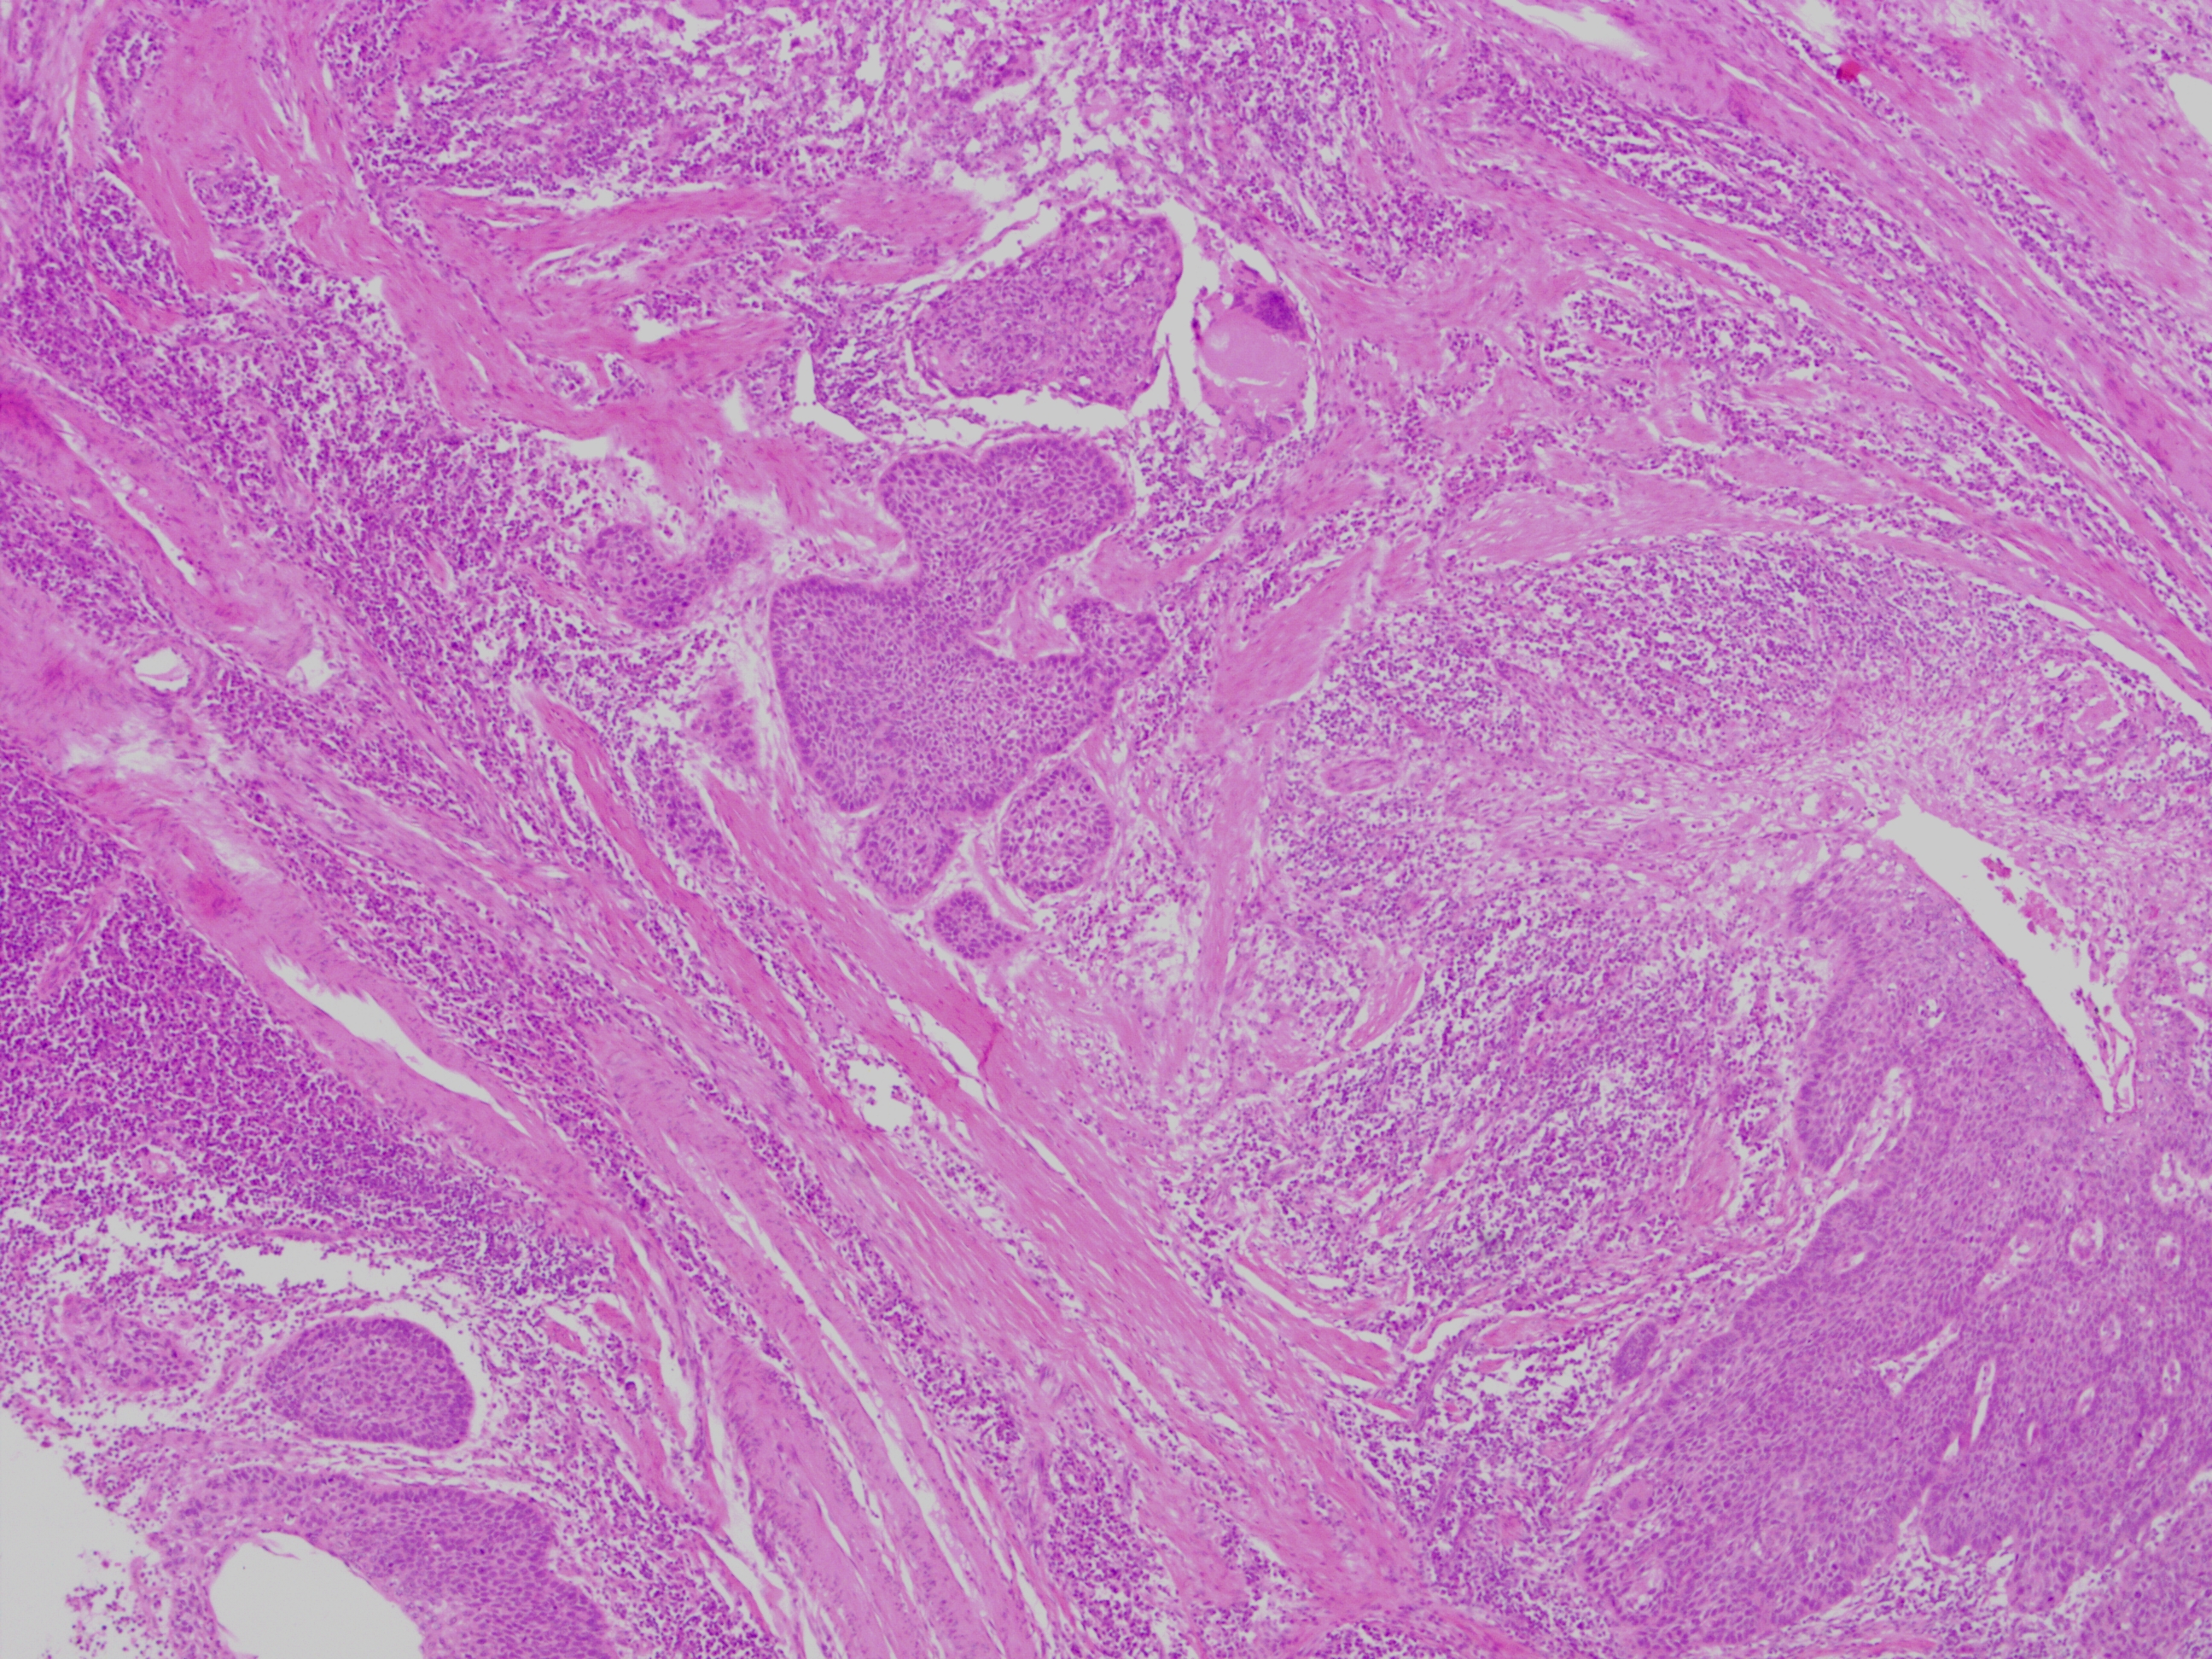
(H&E, original magnification x40)
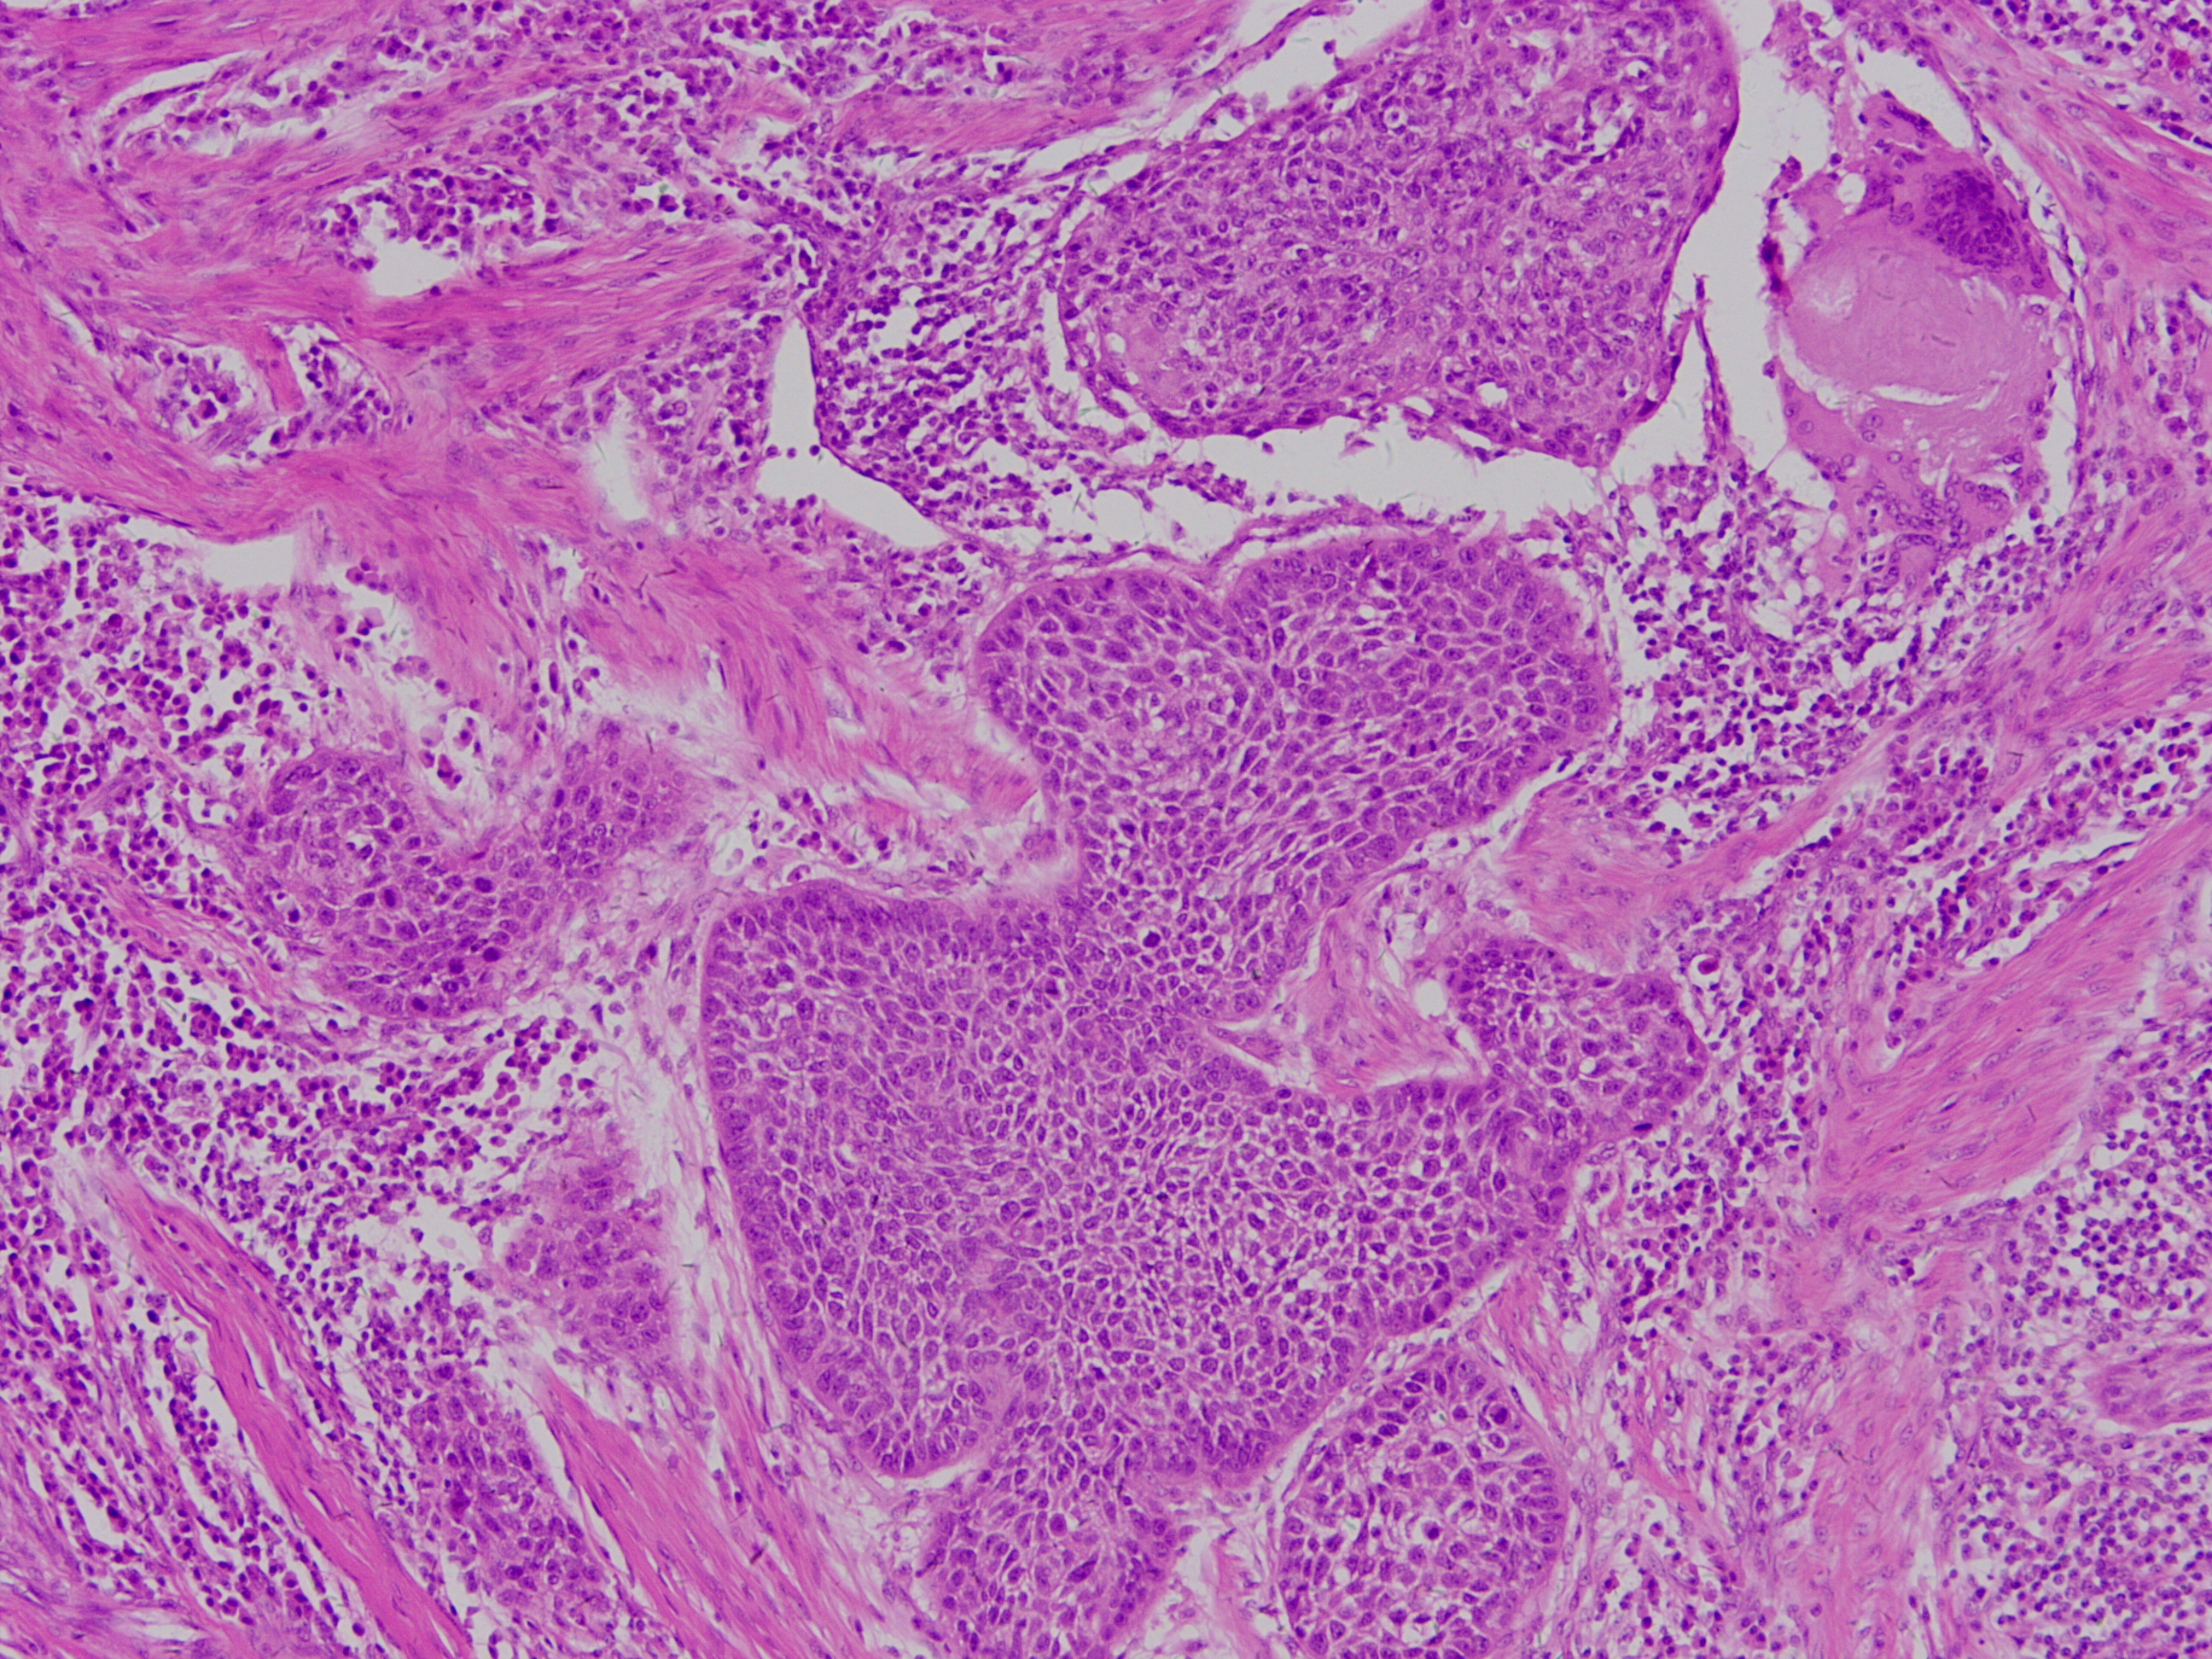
(H&E, original magnification x100)
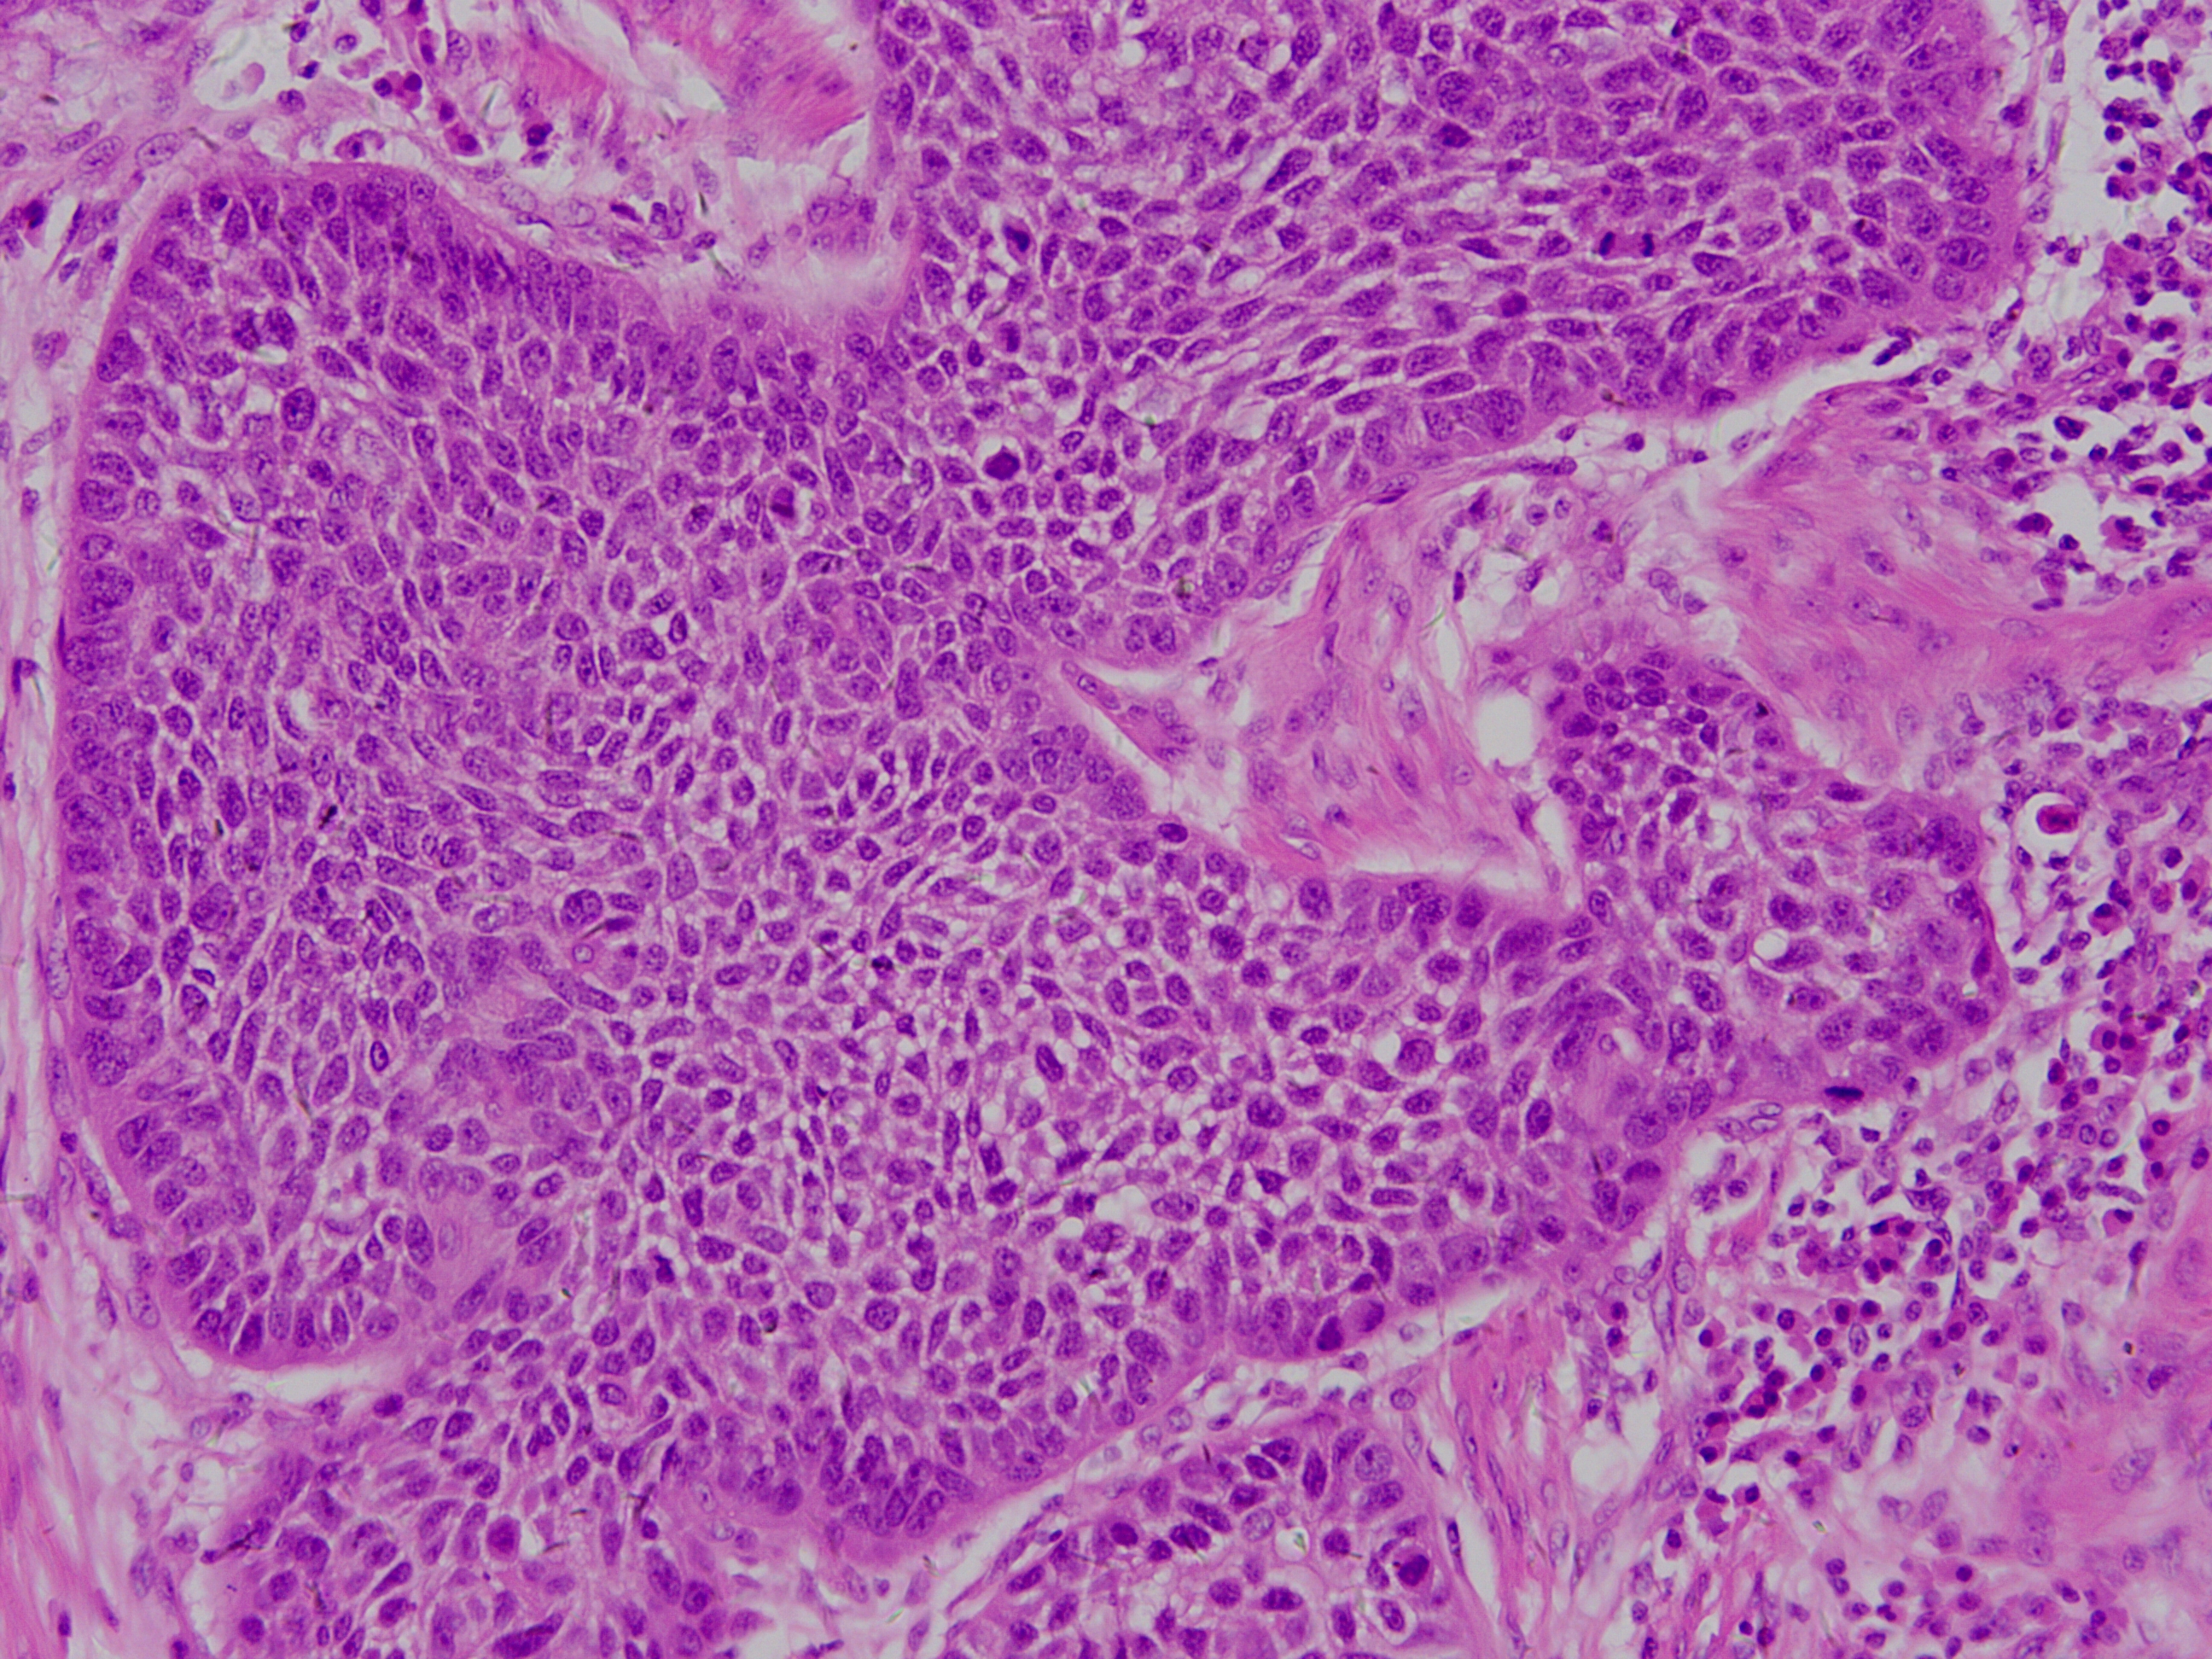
(H&E, original magnification x200)
Formalin-fixed, paraffin-embedded tissue from the gingiva or jaw, stained with H&E; three microscope photos from the core of the tumor.
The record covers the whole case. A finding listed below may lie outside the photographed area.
Diagnosis: squamous cell carcinoma
Differentiation: moderately differentiated
Perineural invasion (PNI): not recorded
Vascular invasion: not recorded
Metastasis to head and neck lymph nodes: not recorded
Resection margin: clear of tumor